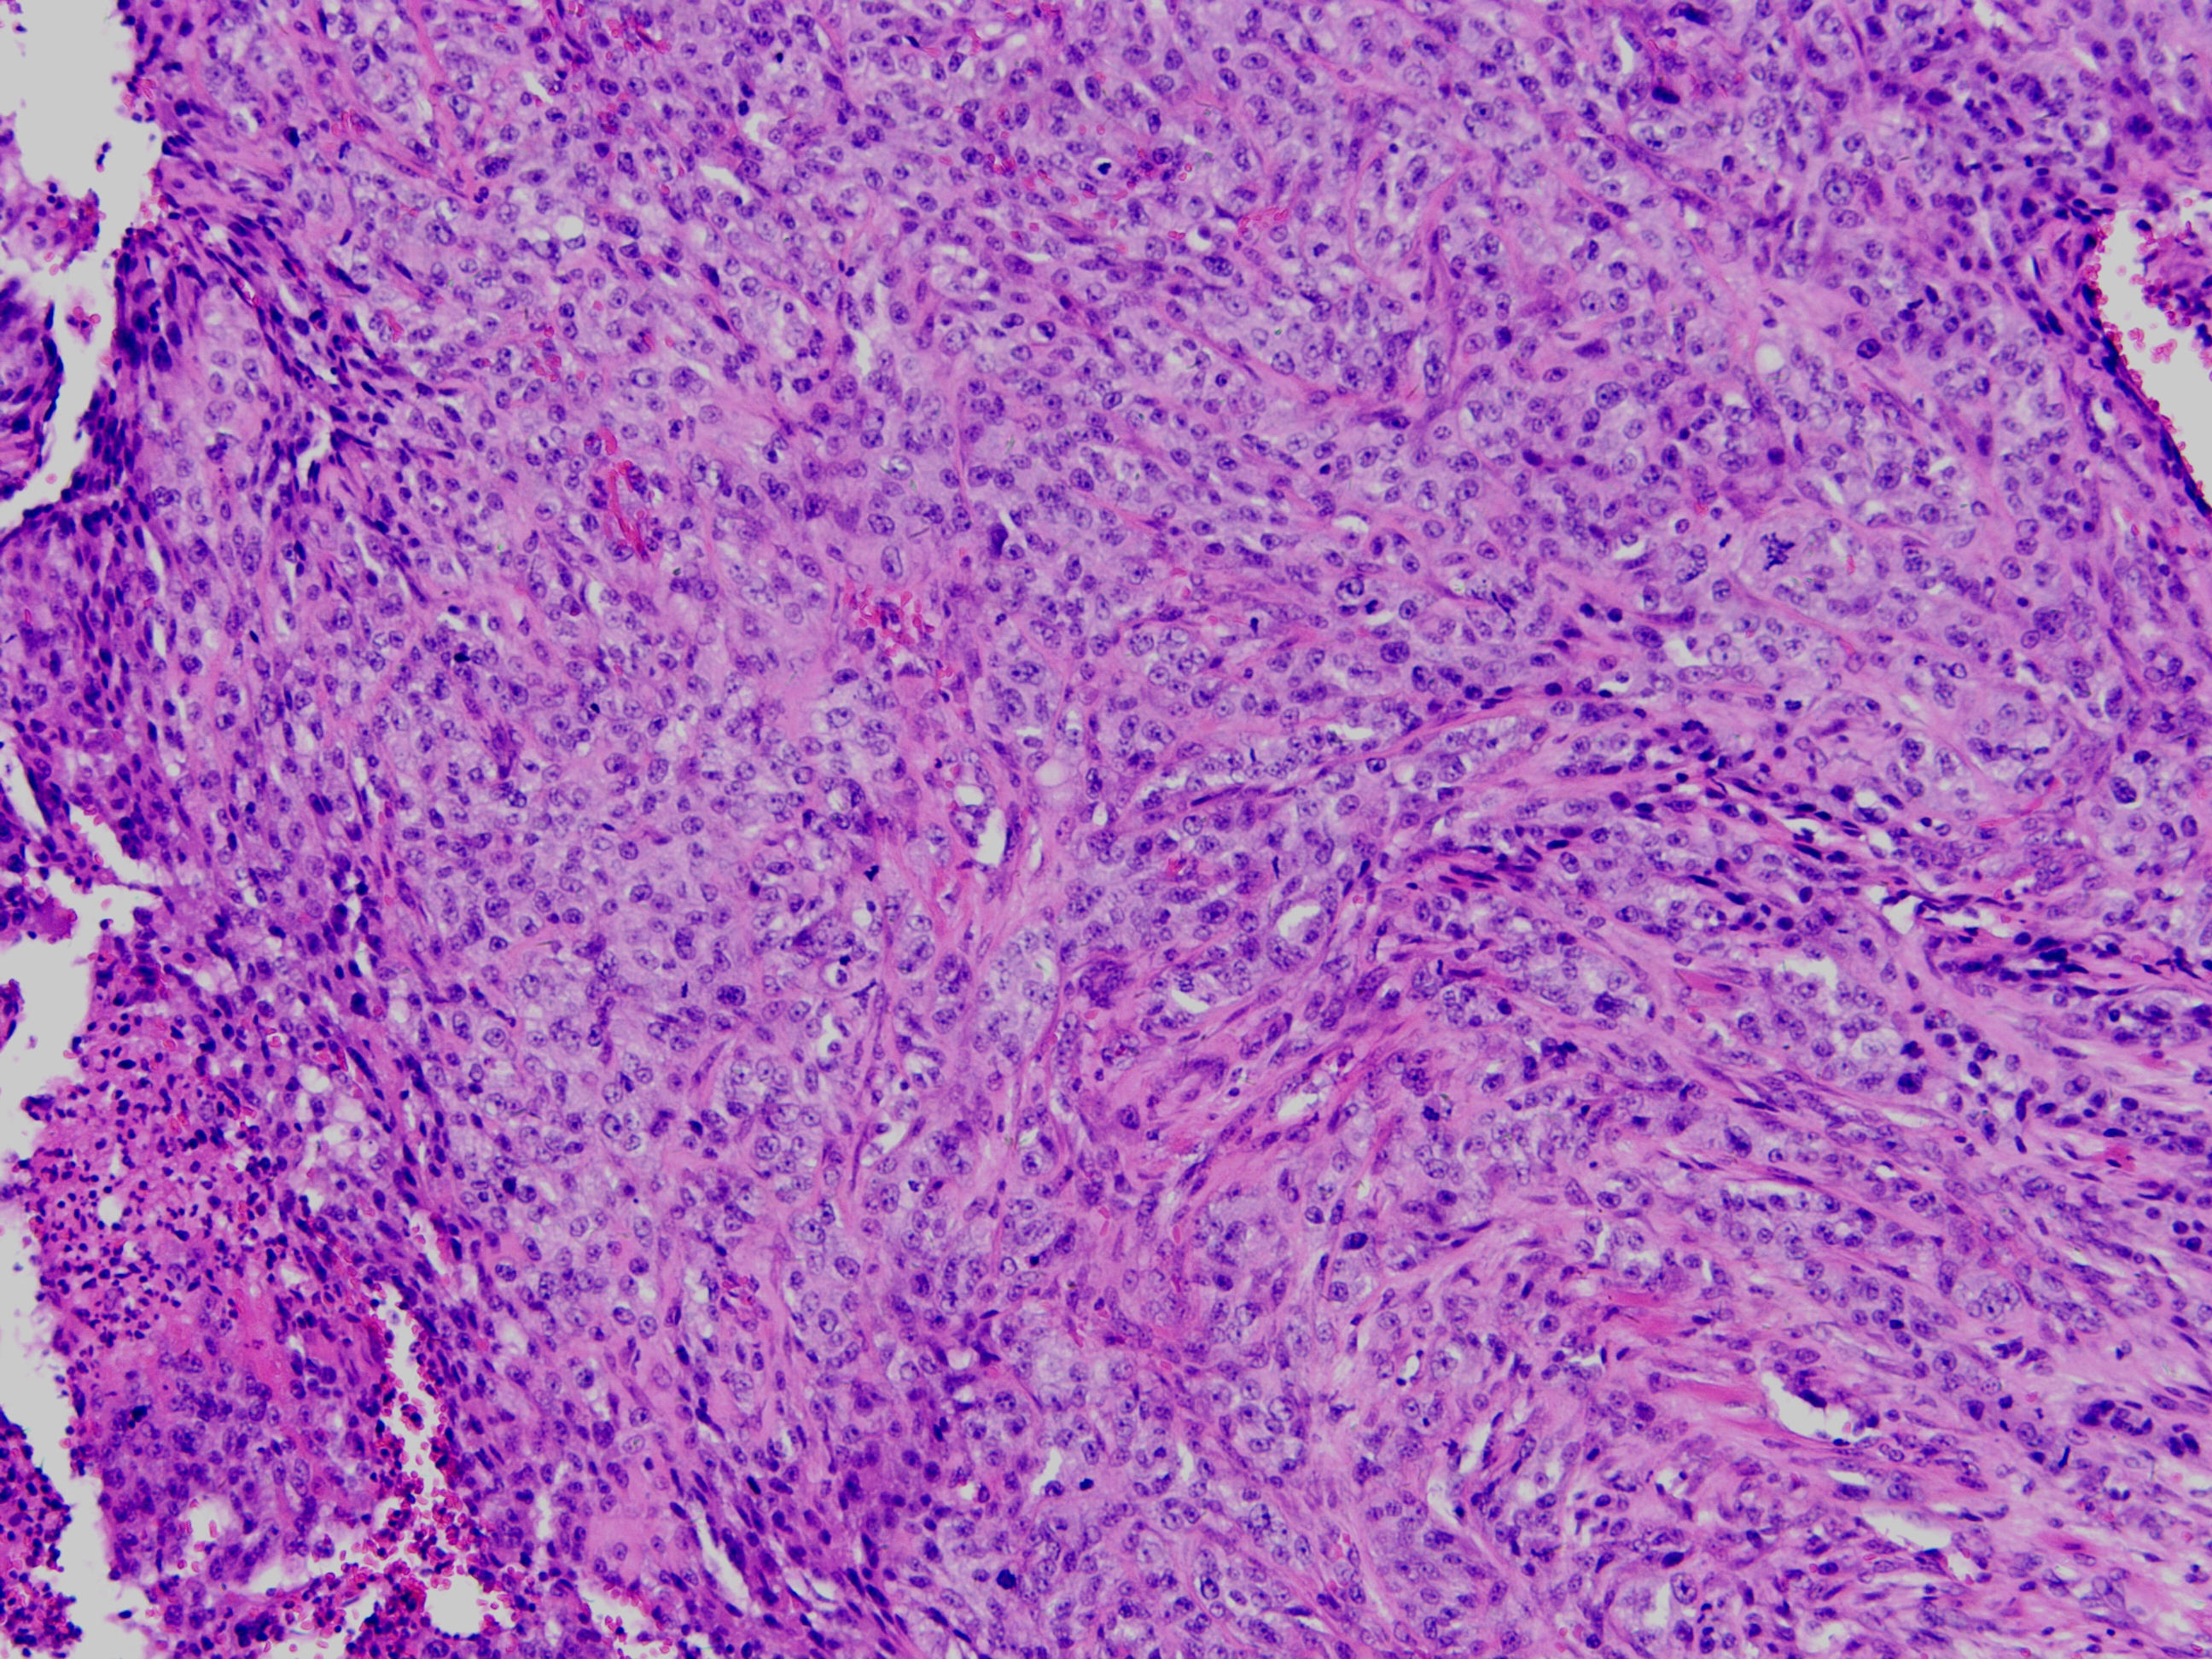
View 1: 10× objective.
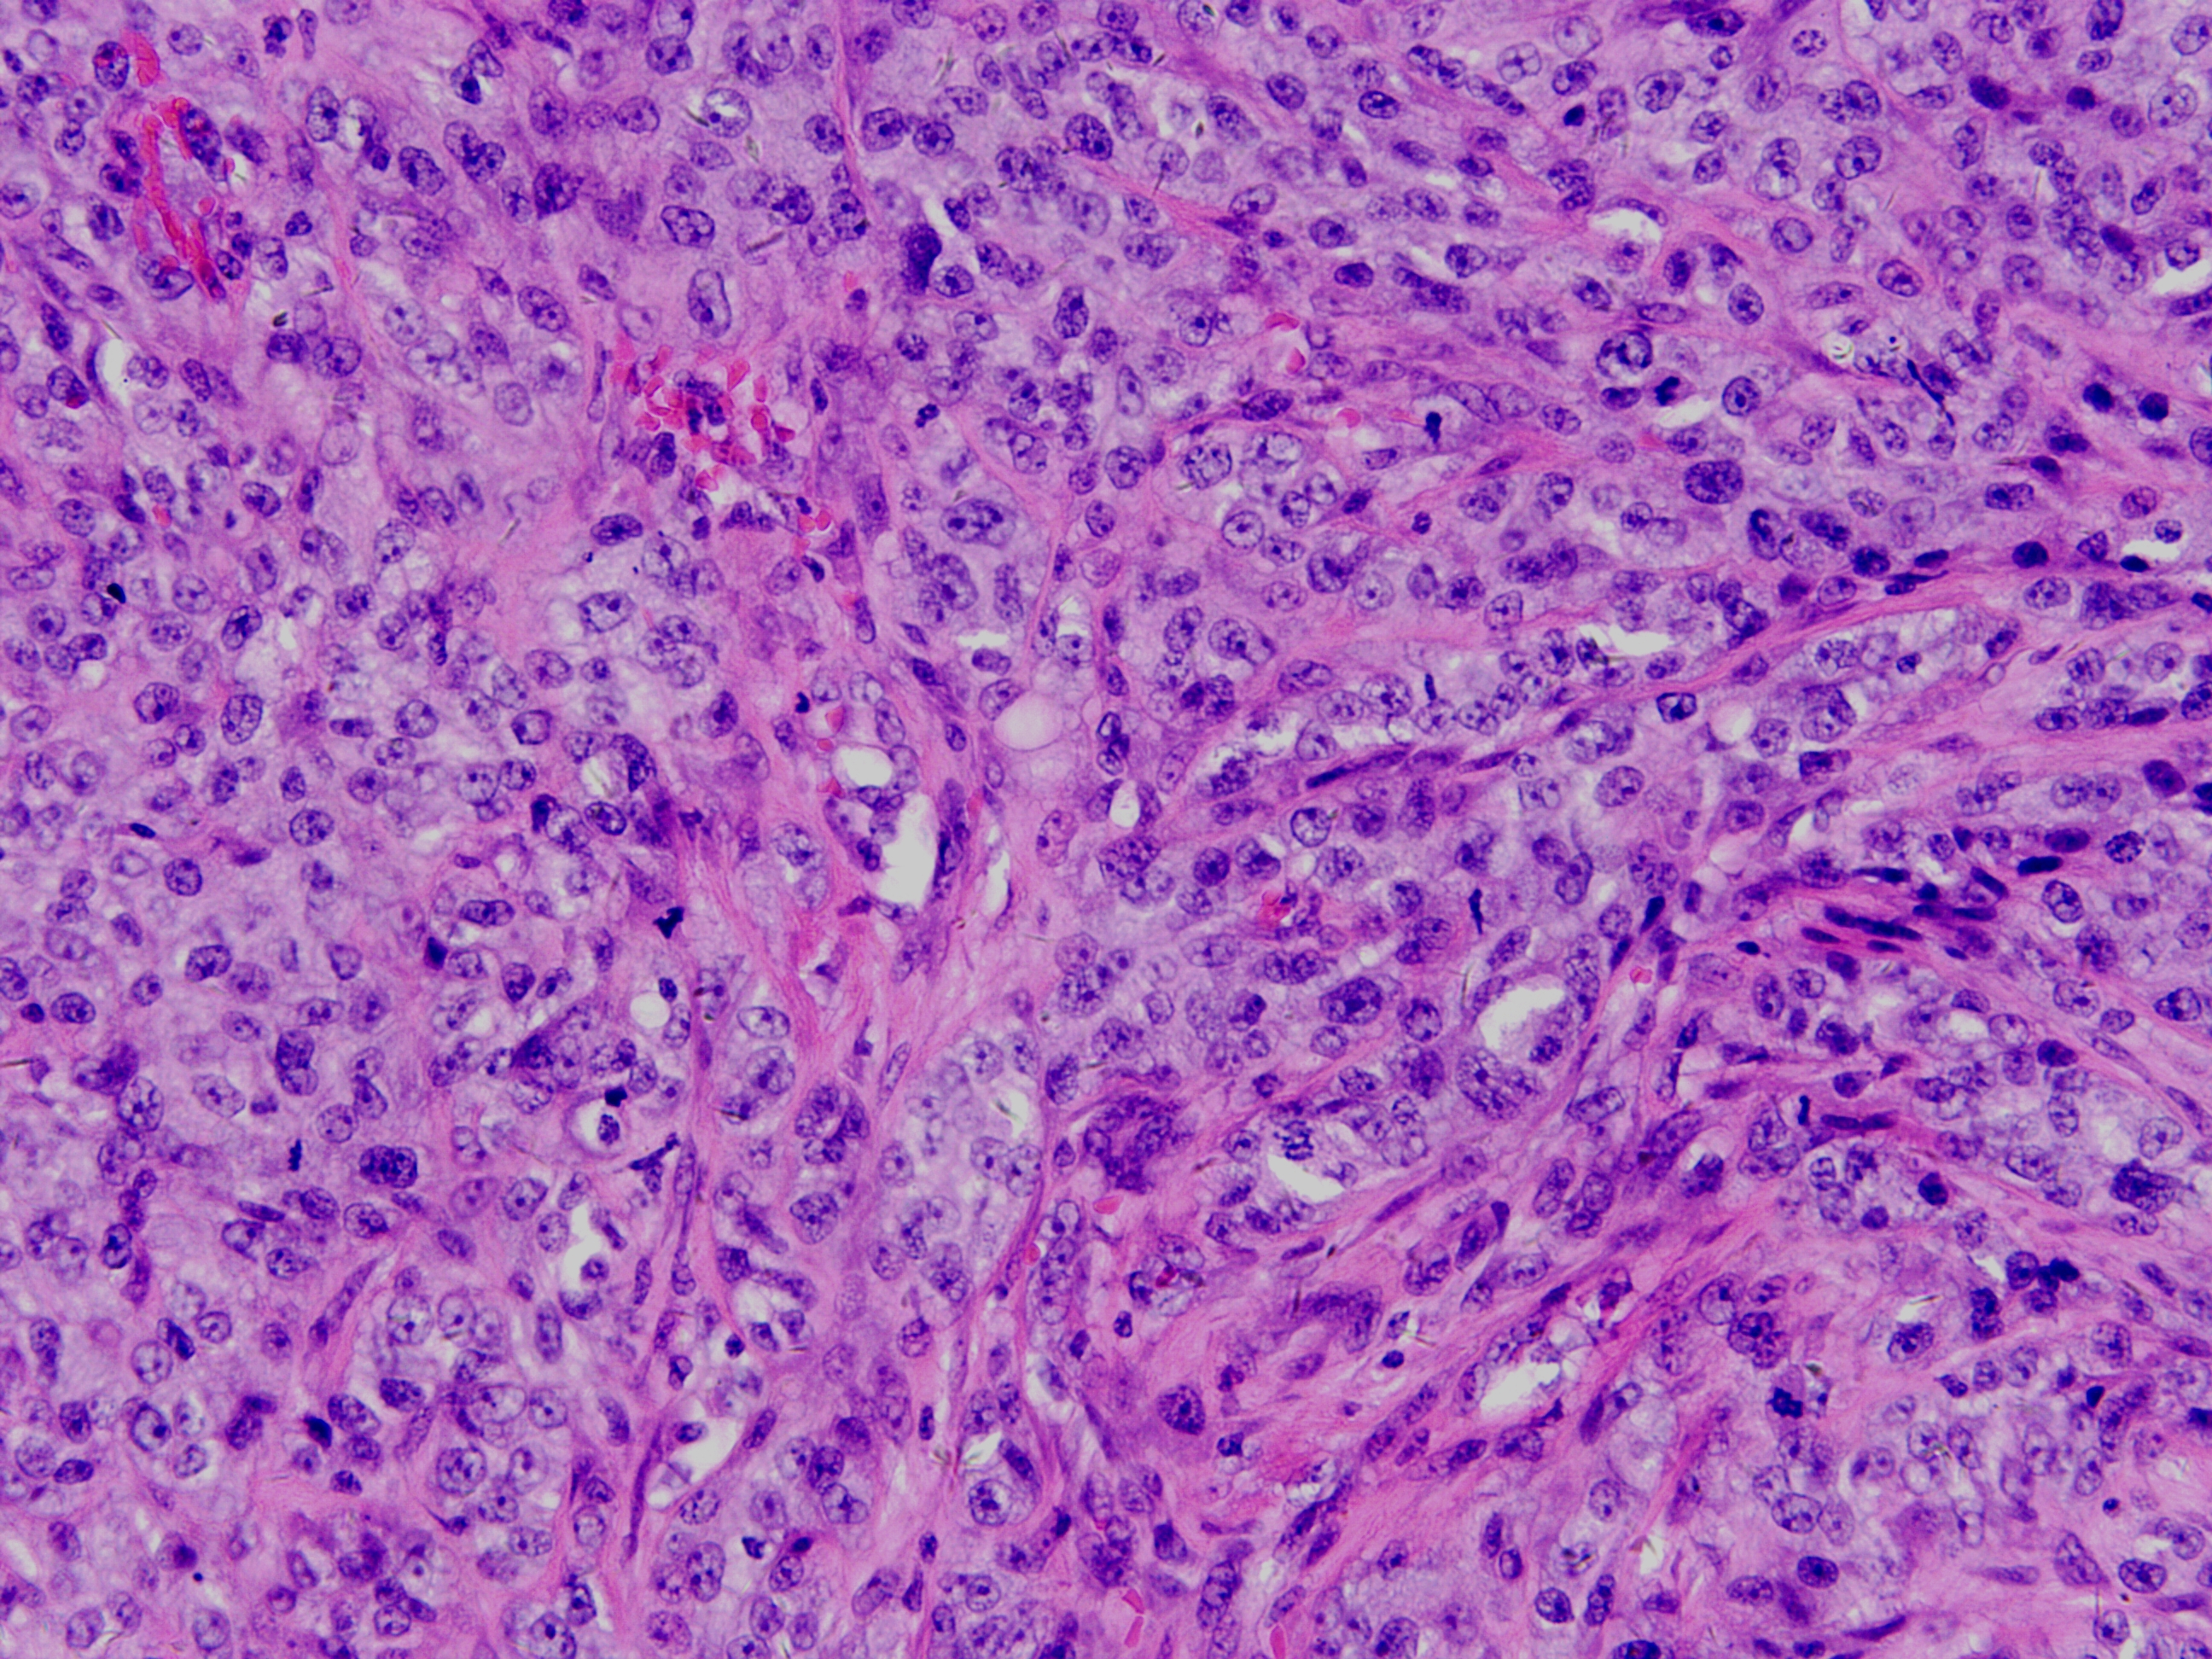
View 2: 20× objective.
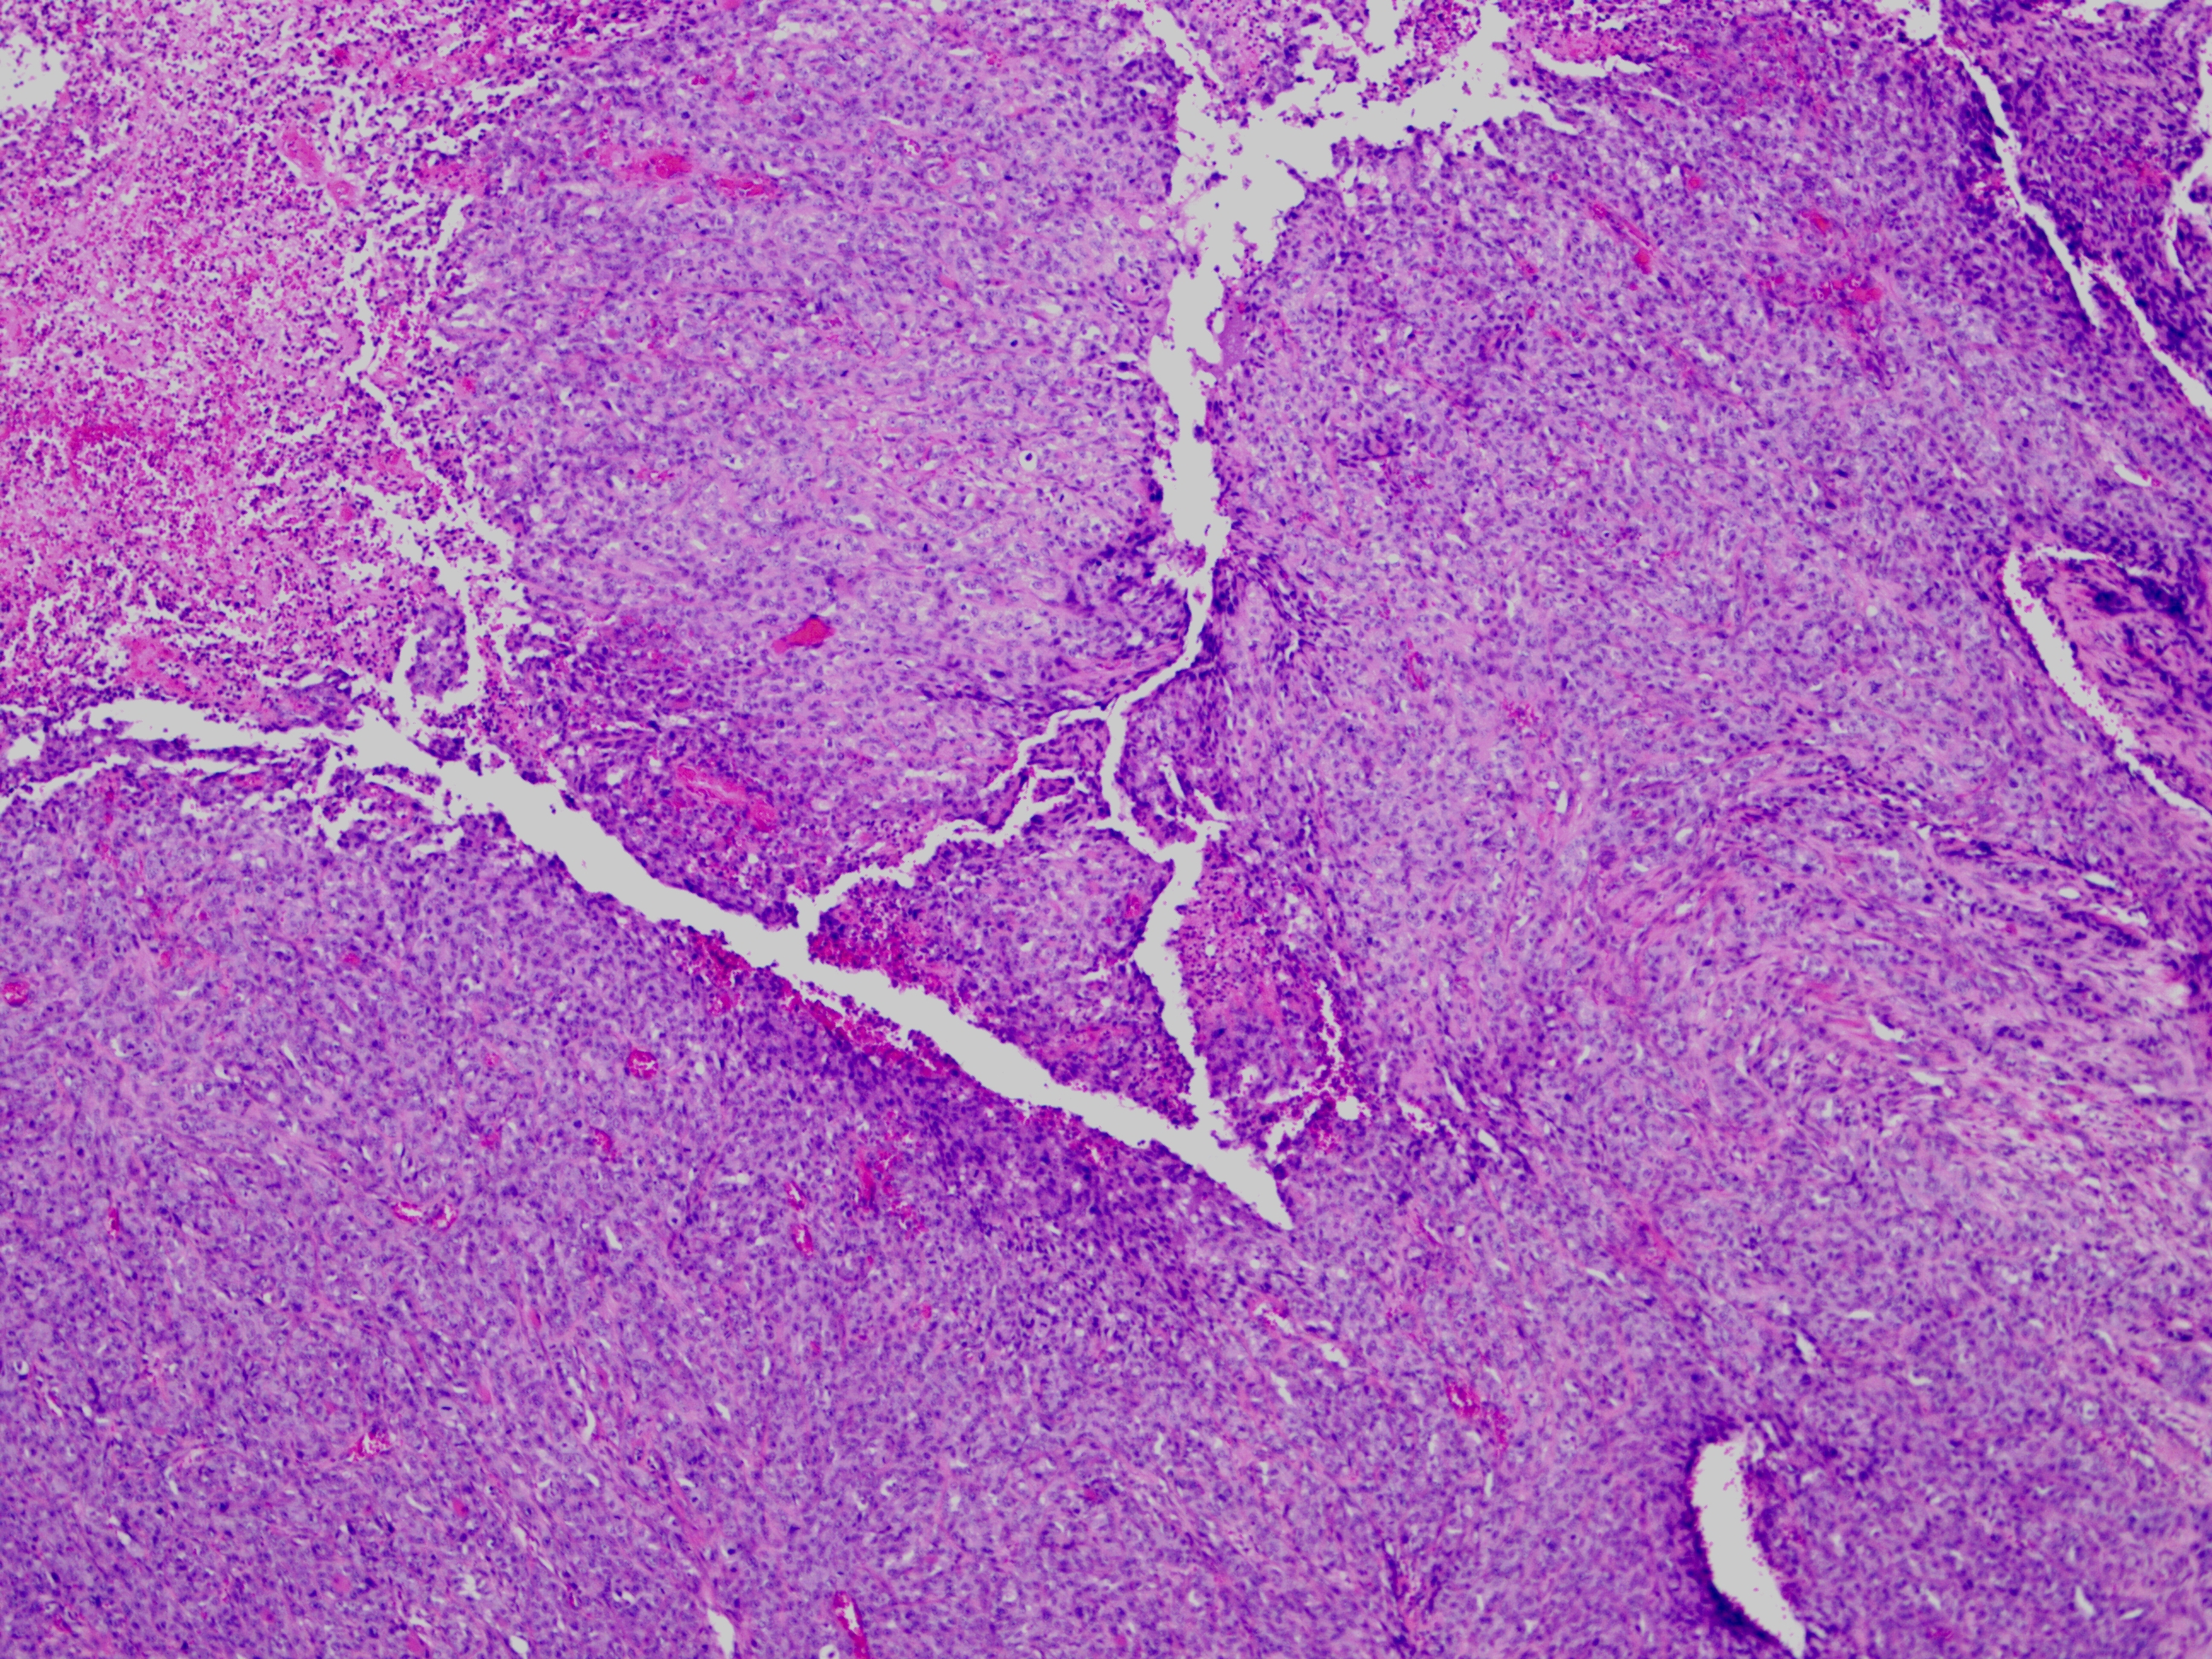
View 3: 4× objective.
H&E section from the tongue showing the tumor core.
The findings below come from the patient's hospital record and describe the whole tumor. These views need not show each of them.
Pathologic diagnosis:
Poorly differentiated oral squamous cell carcinoma.
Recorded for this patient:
The record also documents vascular invasion and metastasis to head and neck lymph nodes. The record shows no perineural invasion. The resection margin was recorded as negative.